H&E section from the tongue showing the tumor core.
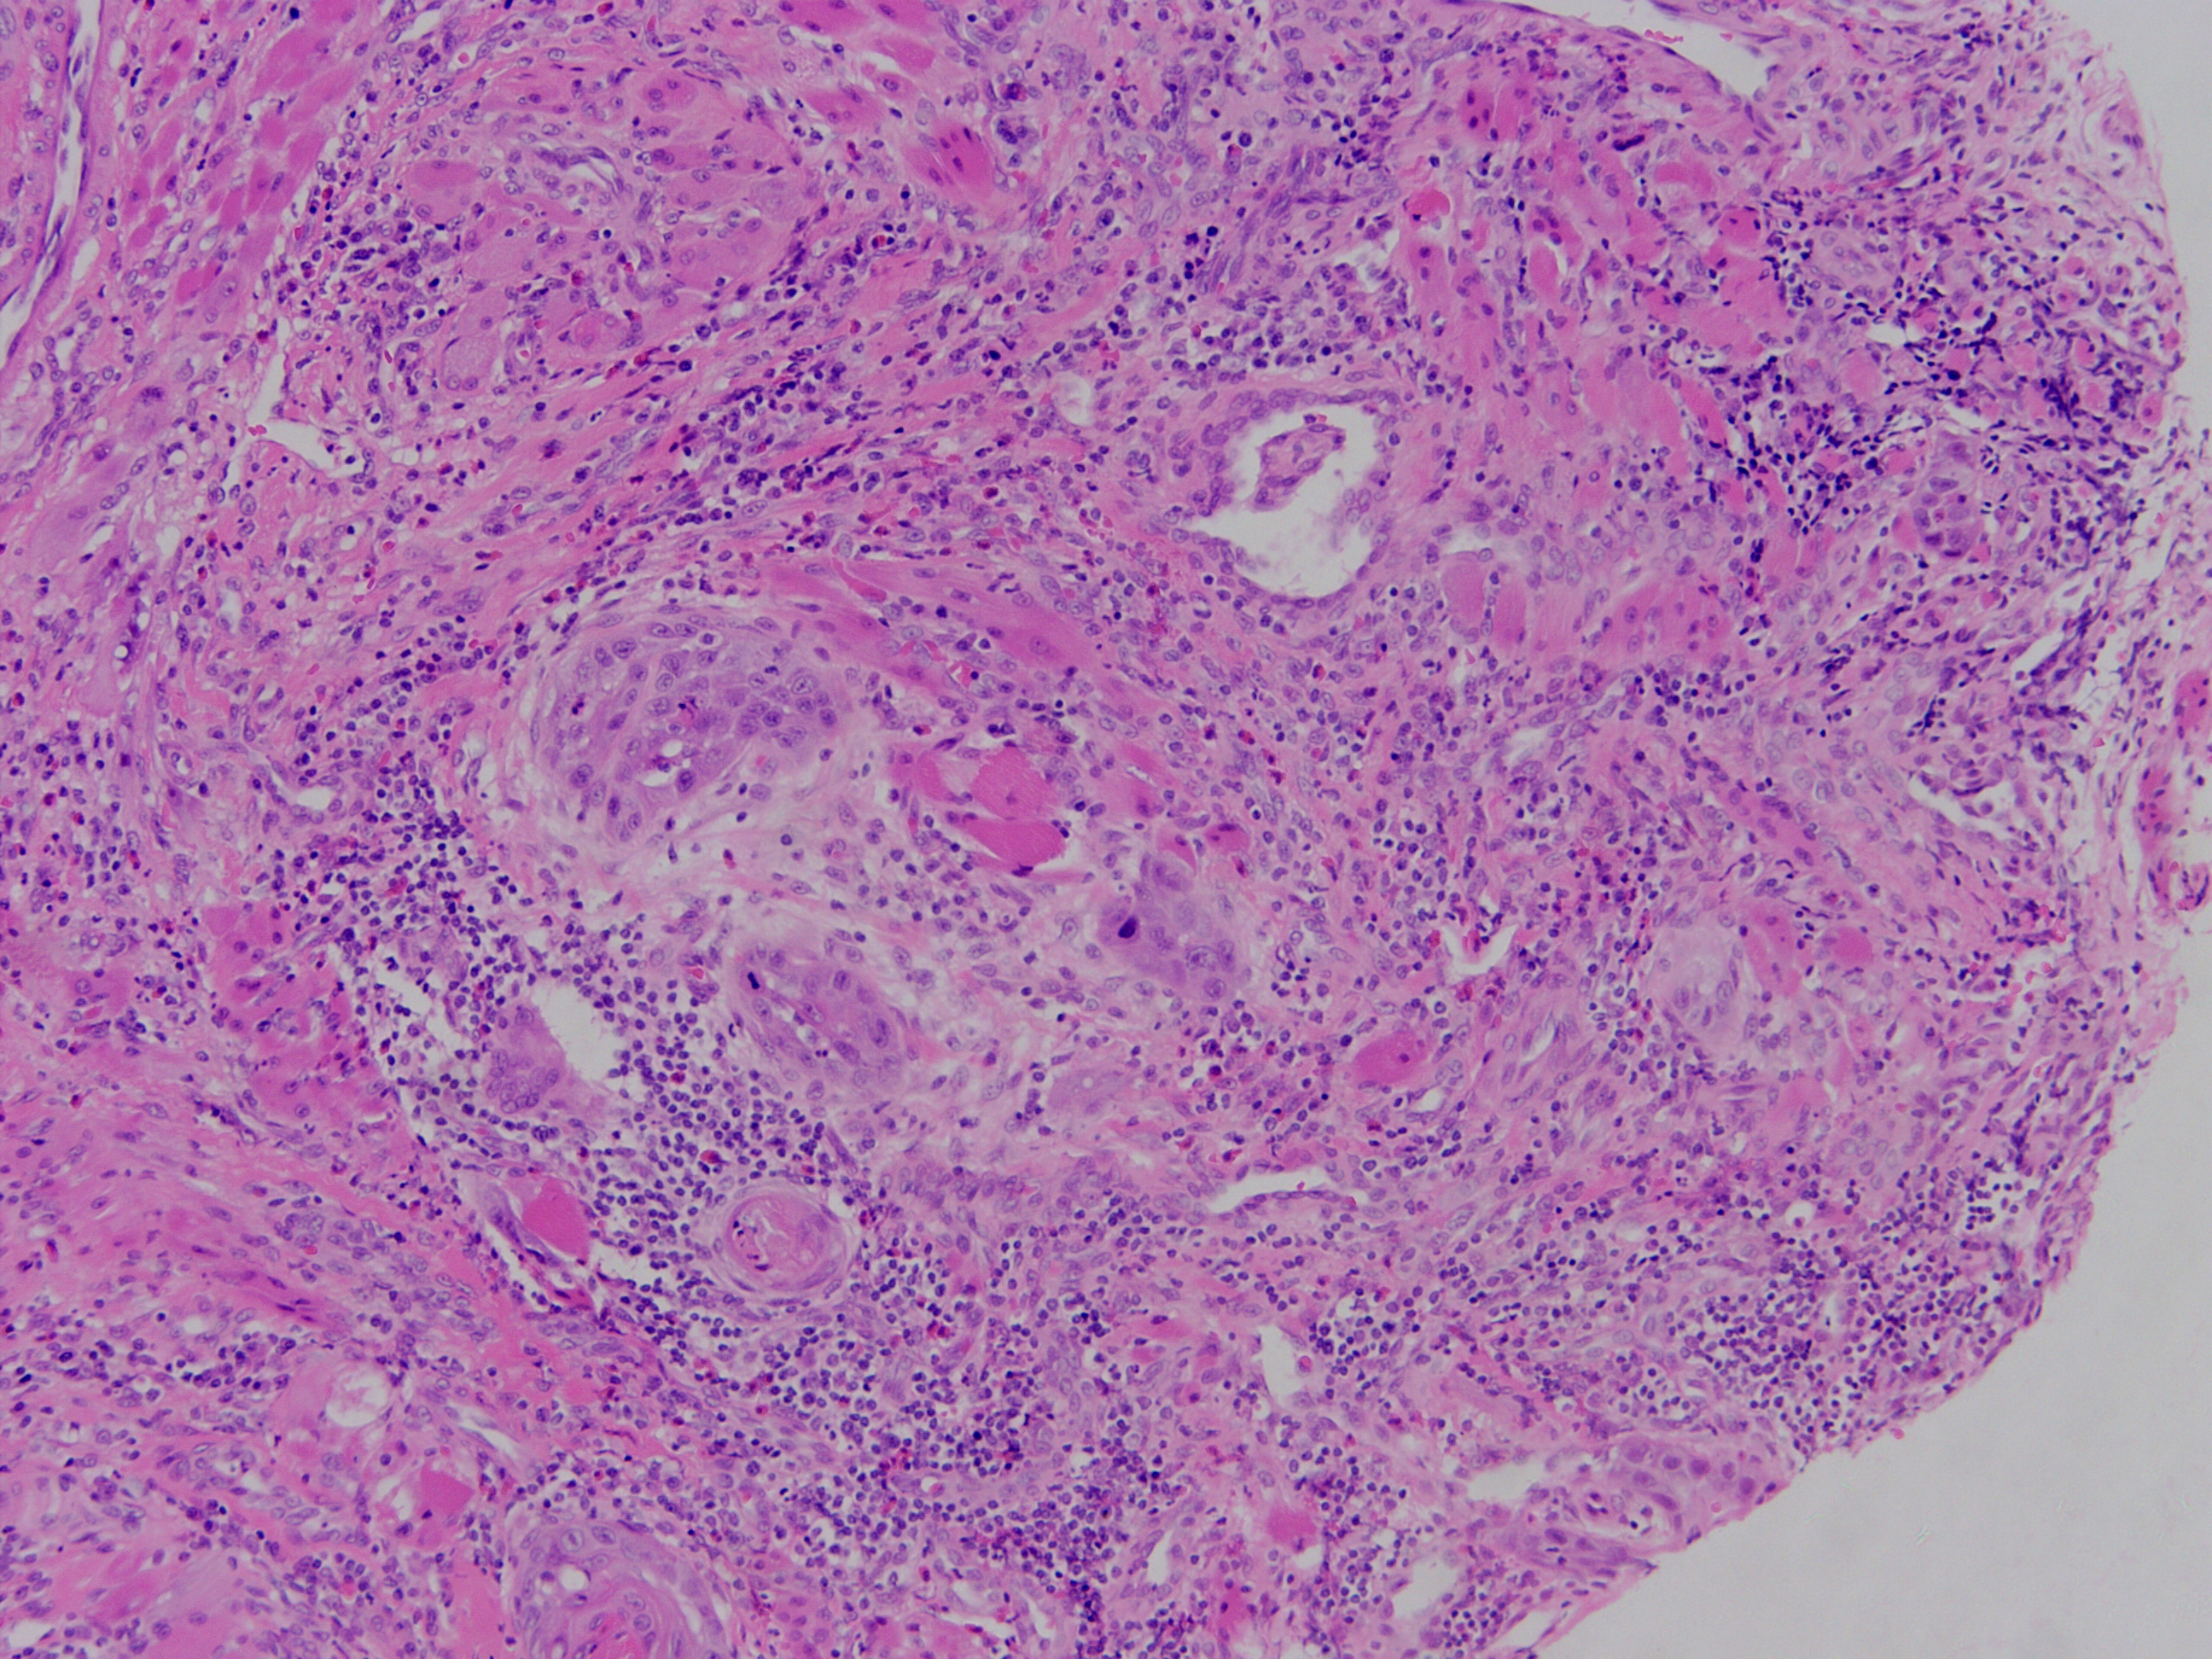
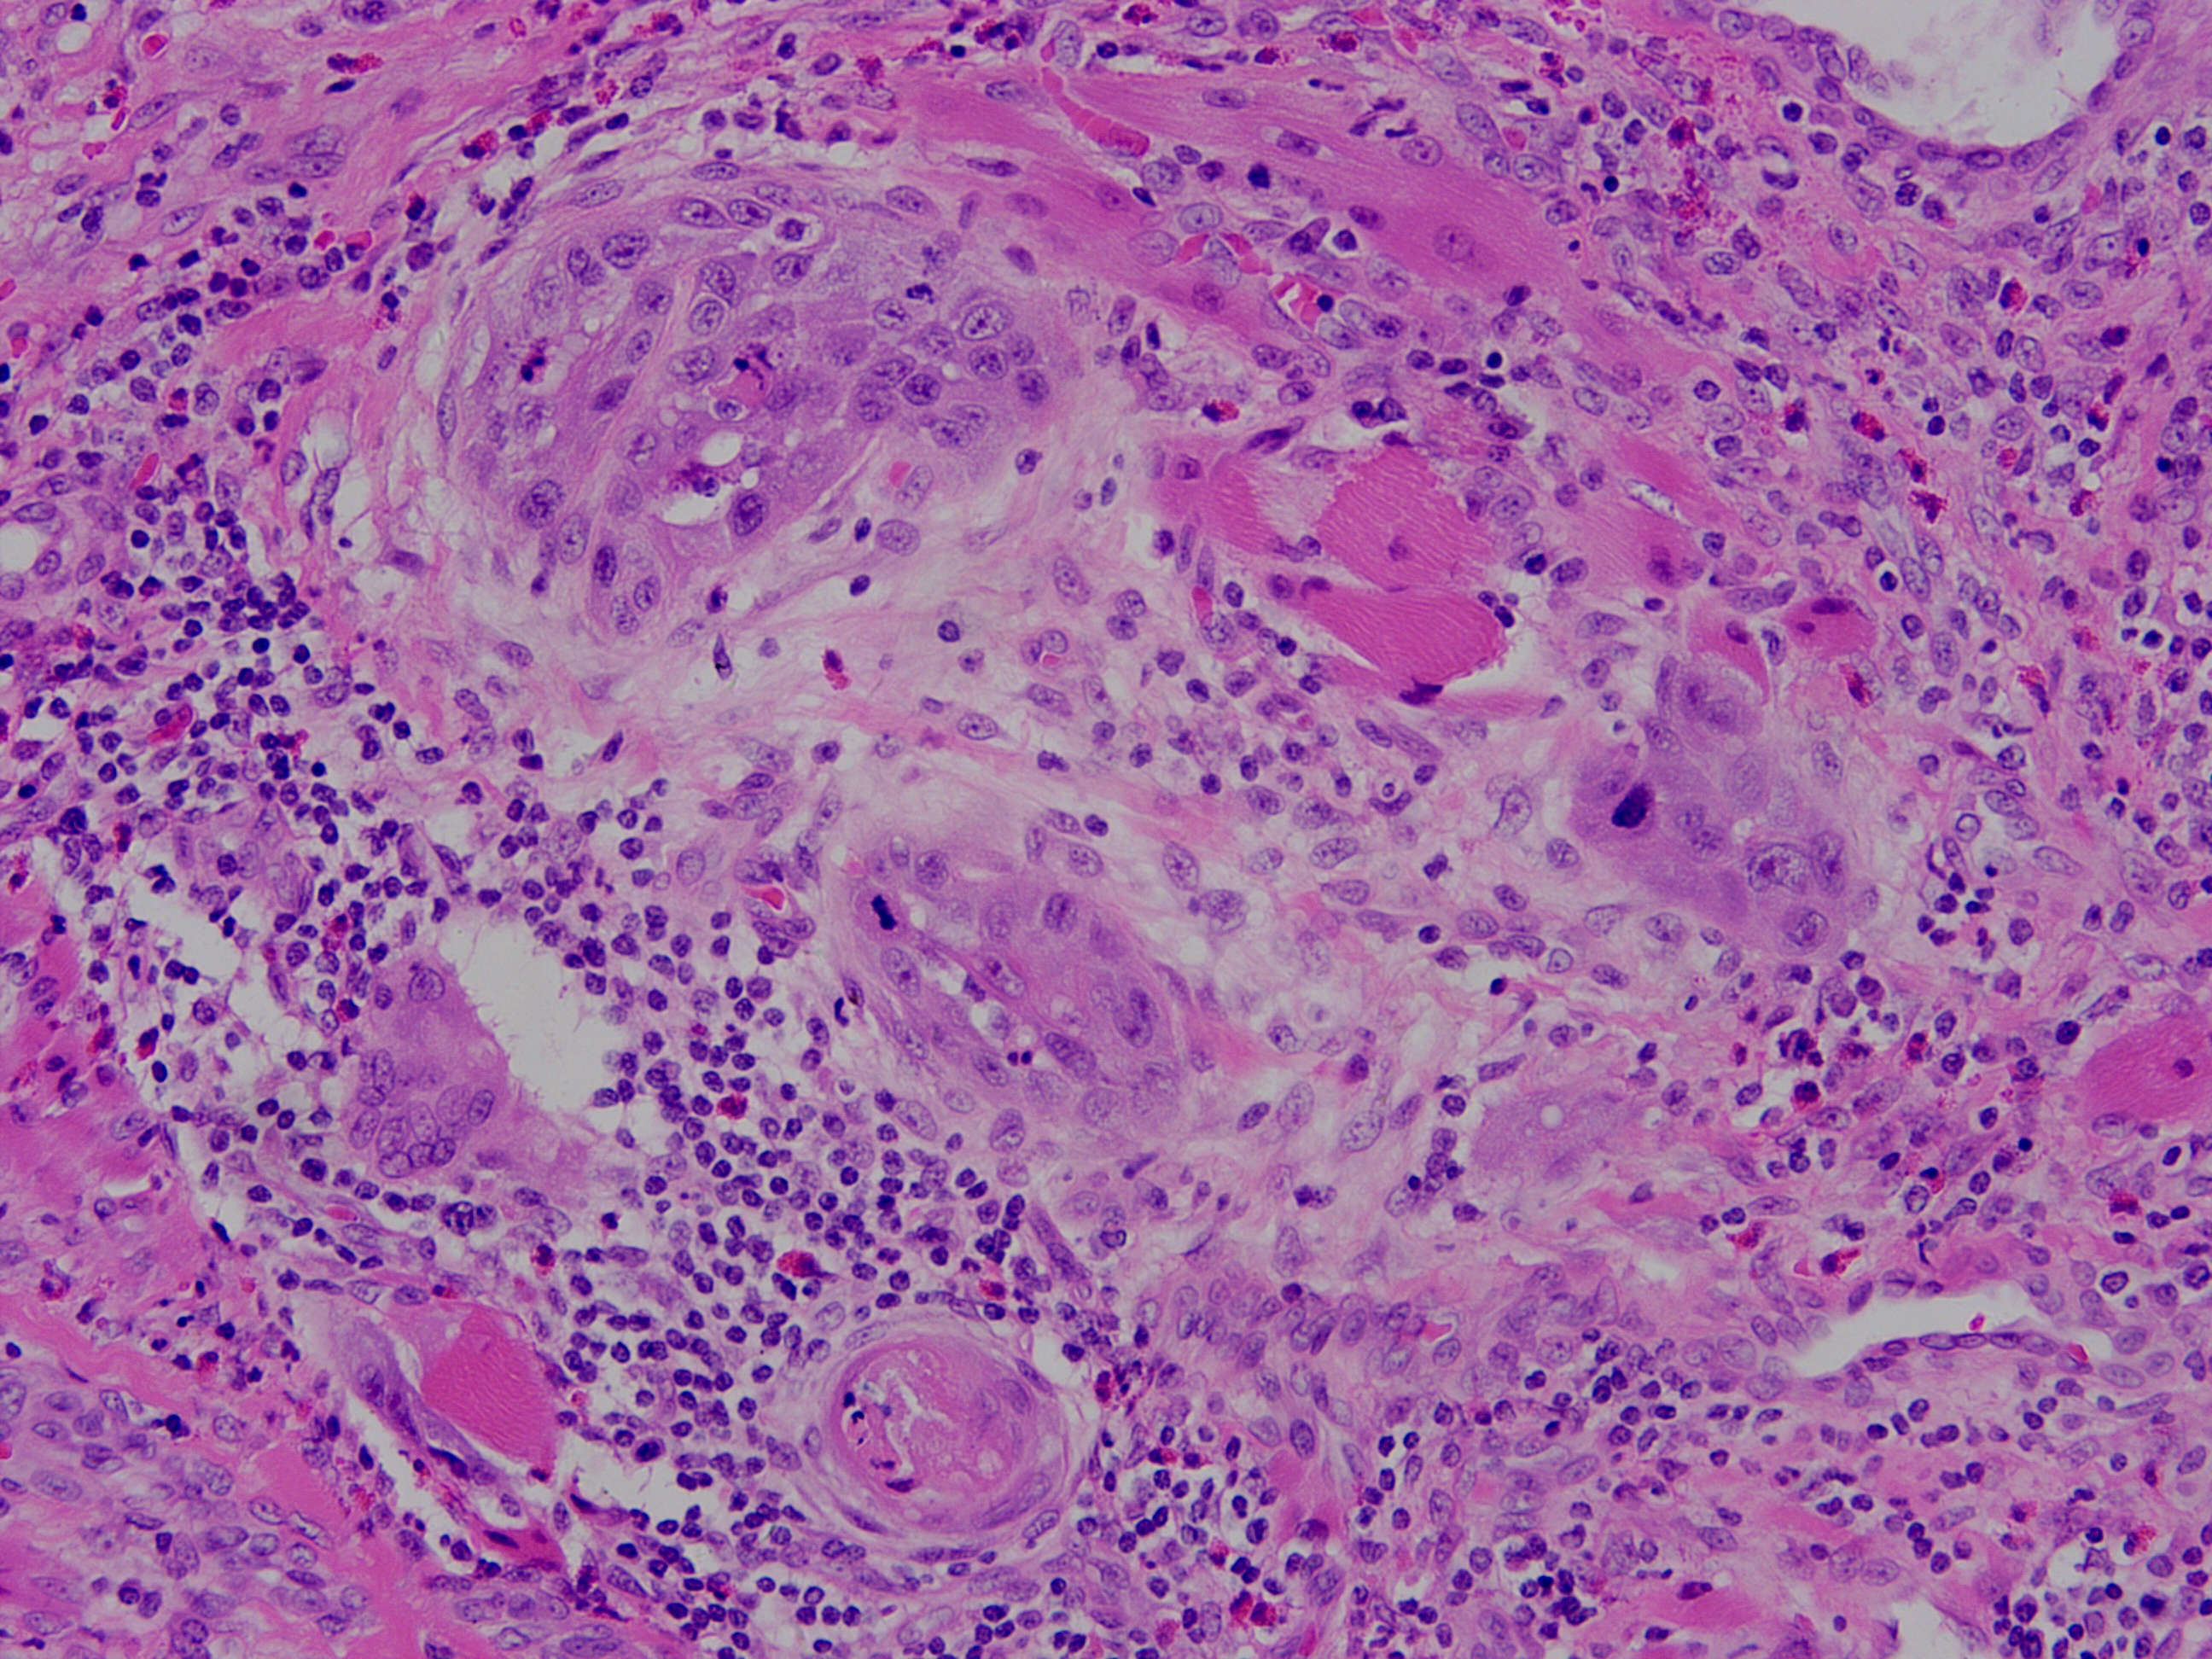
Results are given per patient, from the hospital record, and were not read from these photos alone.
The diagnosis is well differentiated squamous cell carcinoma (G1). The record does not list vascular invasion, perineural invasion (PNI) or lymph node metastasis. The resection margin was clear of tumor.